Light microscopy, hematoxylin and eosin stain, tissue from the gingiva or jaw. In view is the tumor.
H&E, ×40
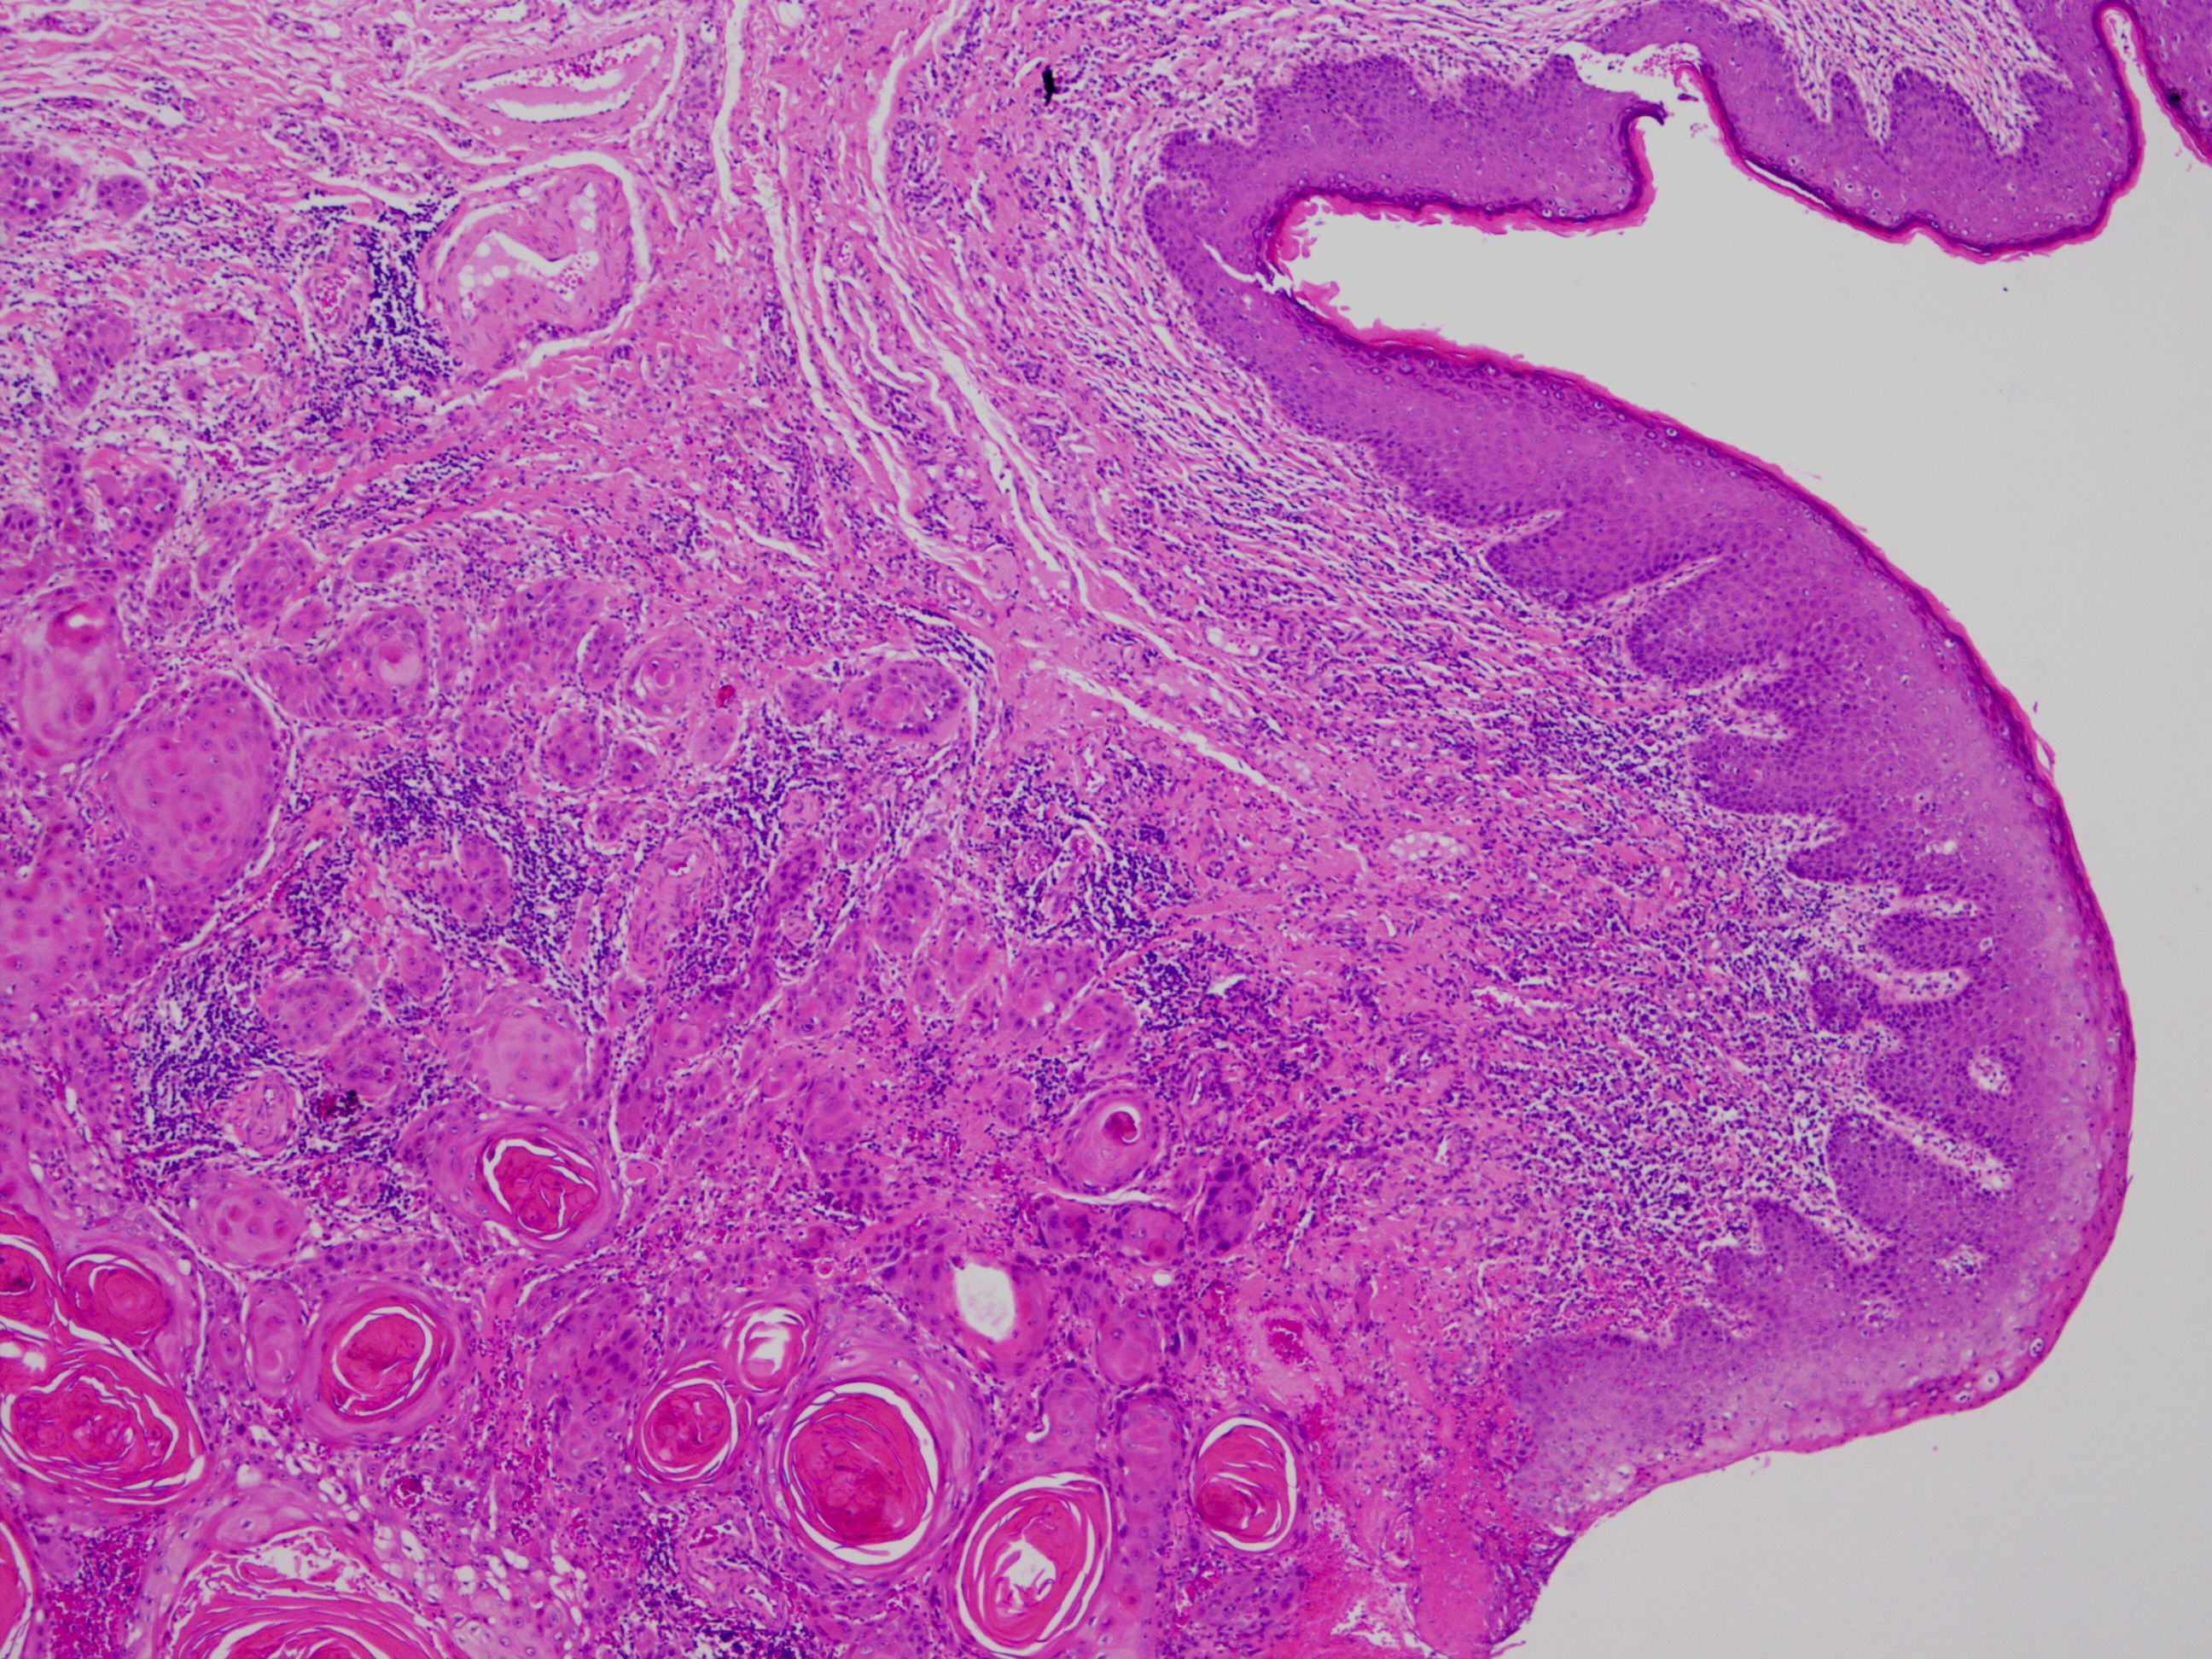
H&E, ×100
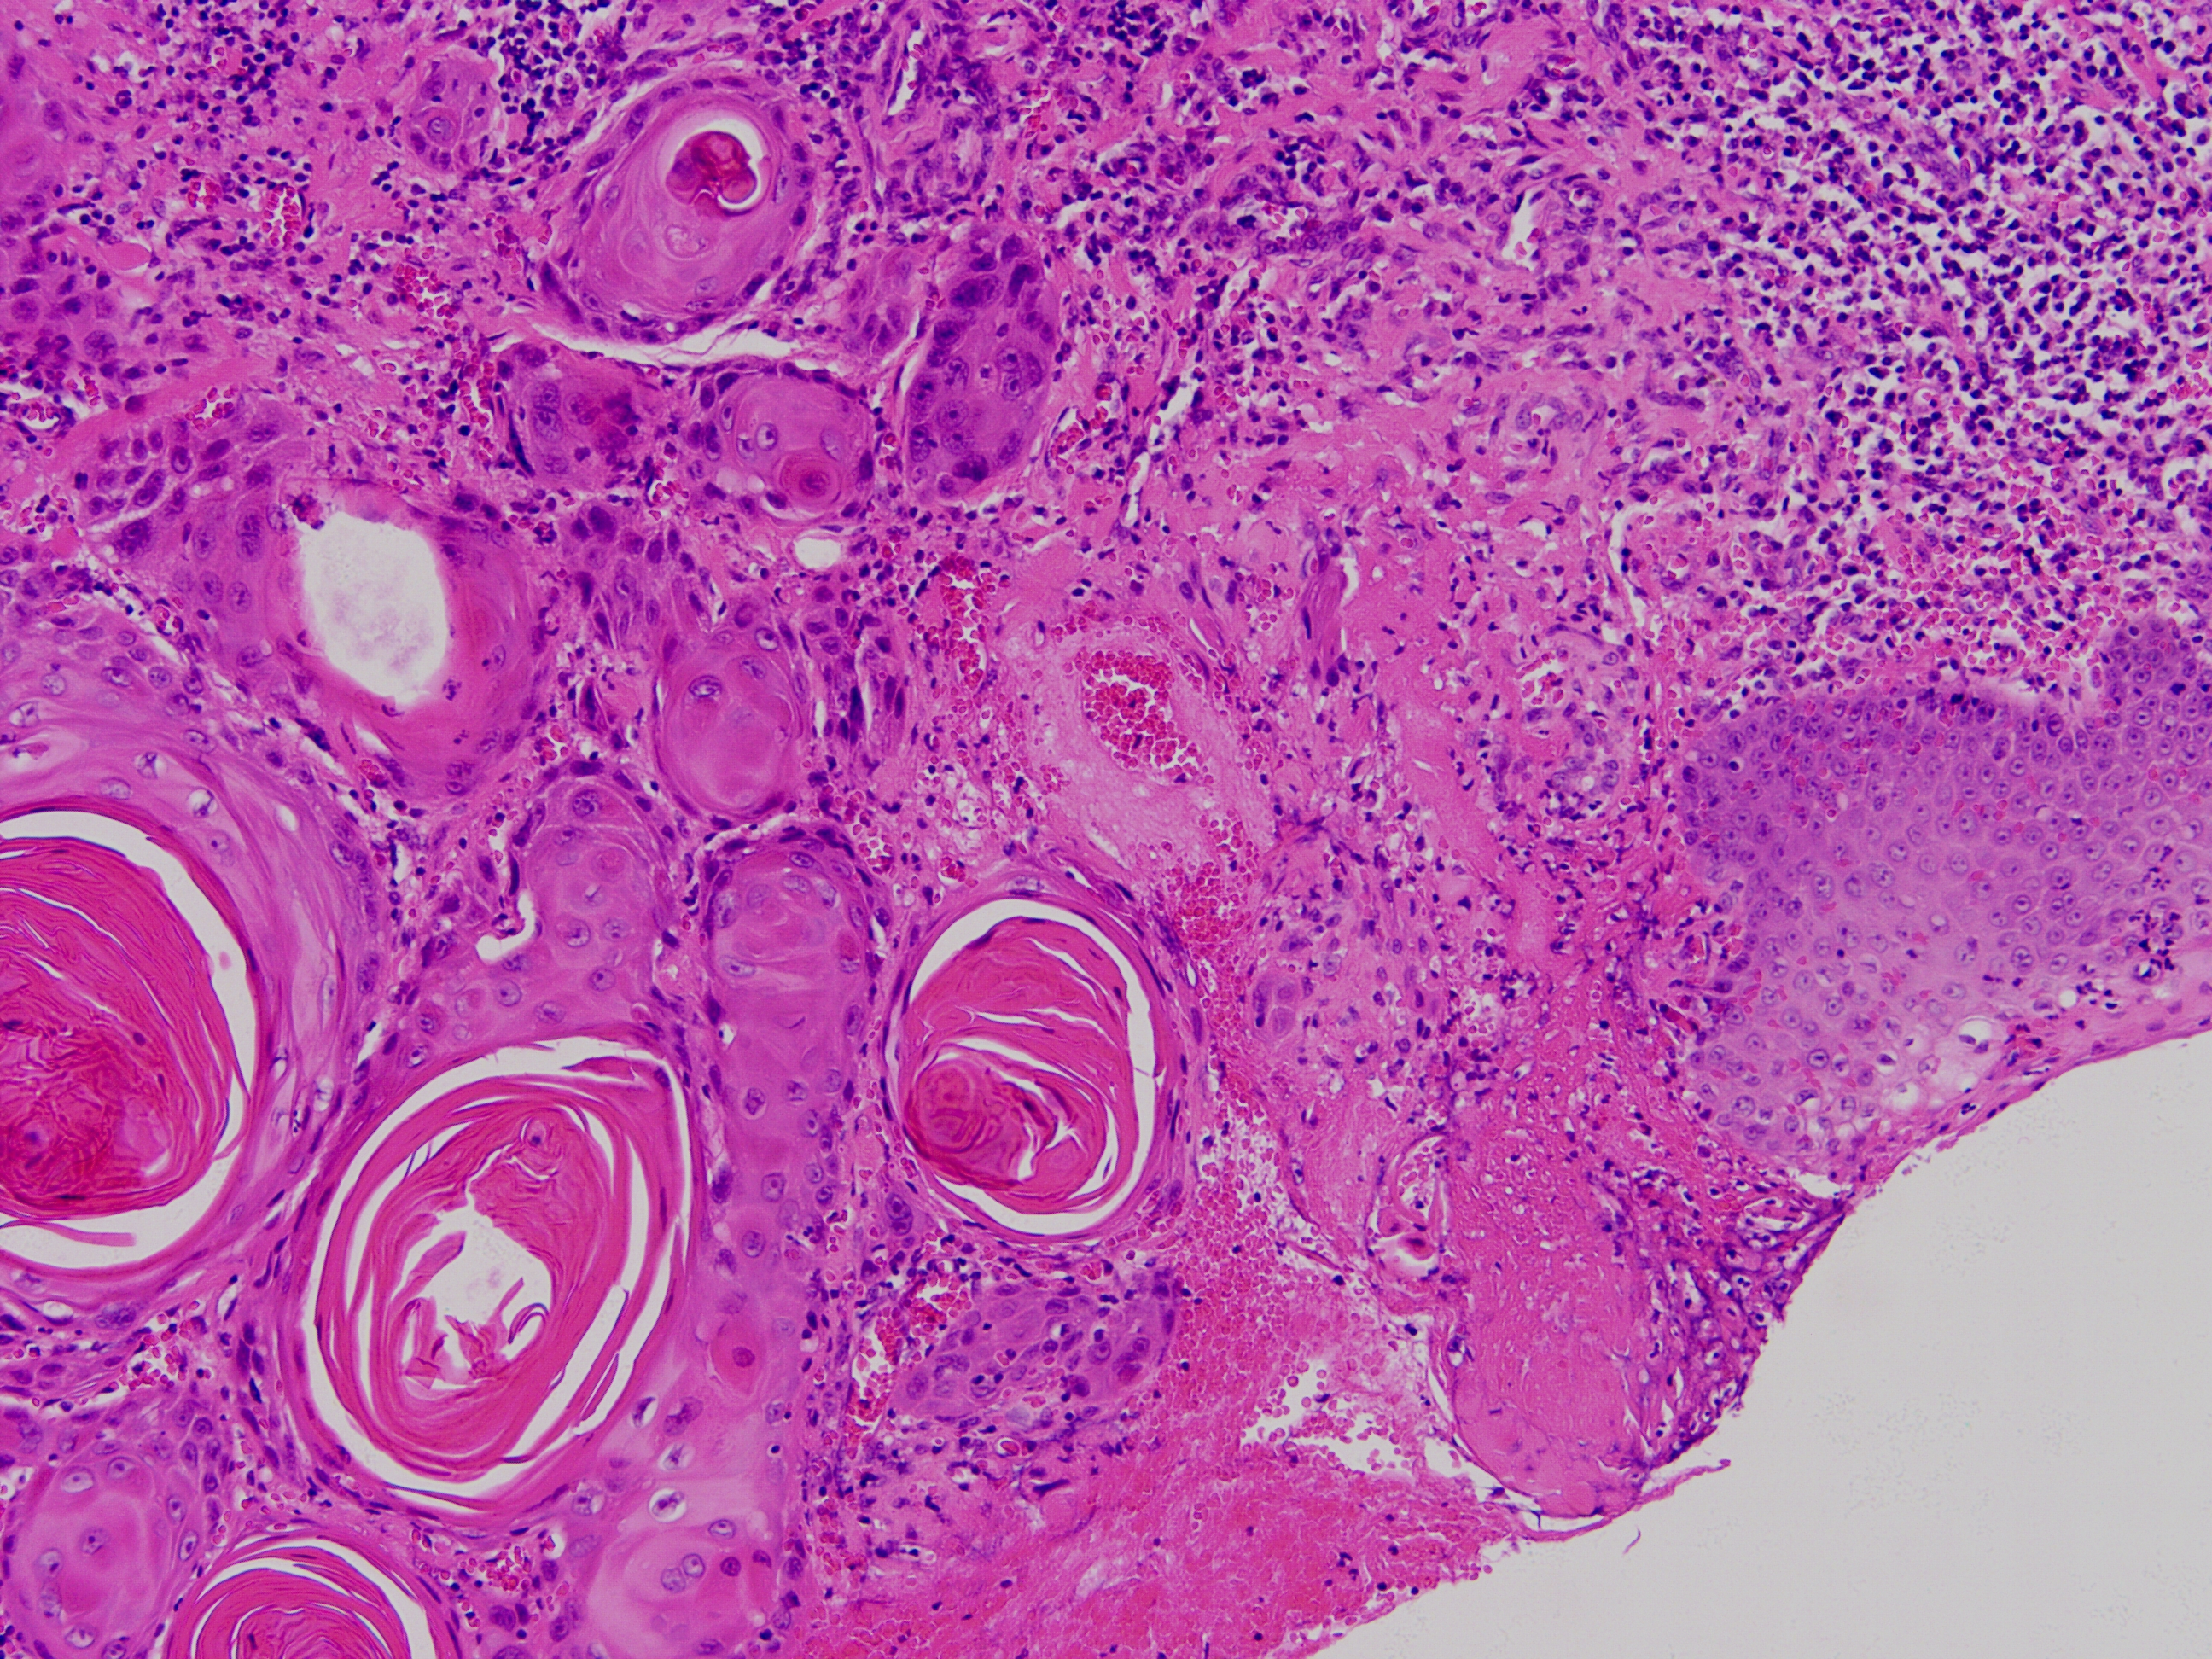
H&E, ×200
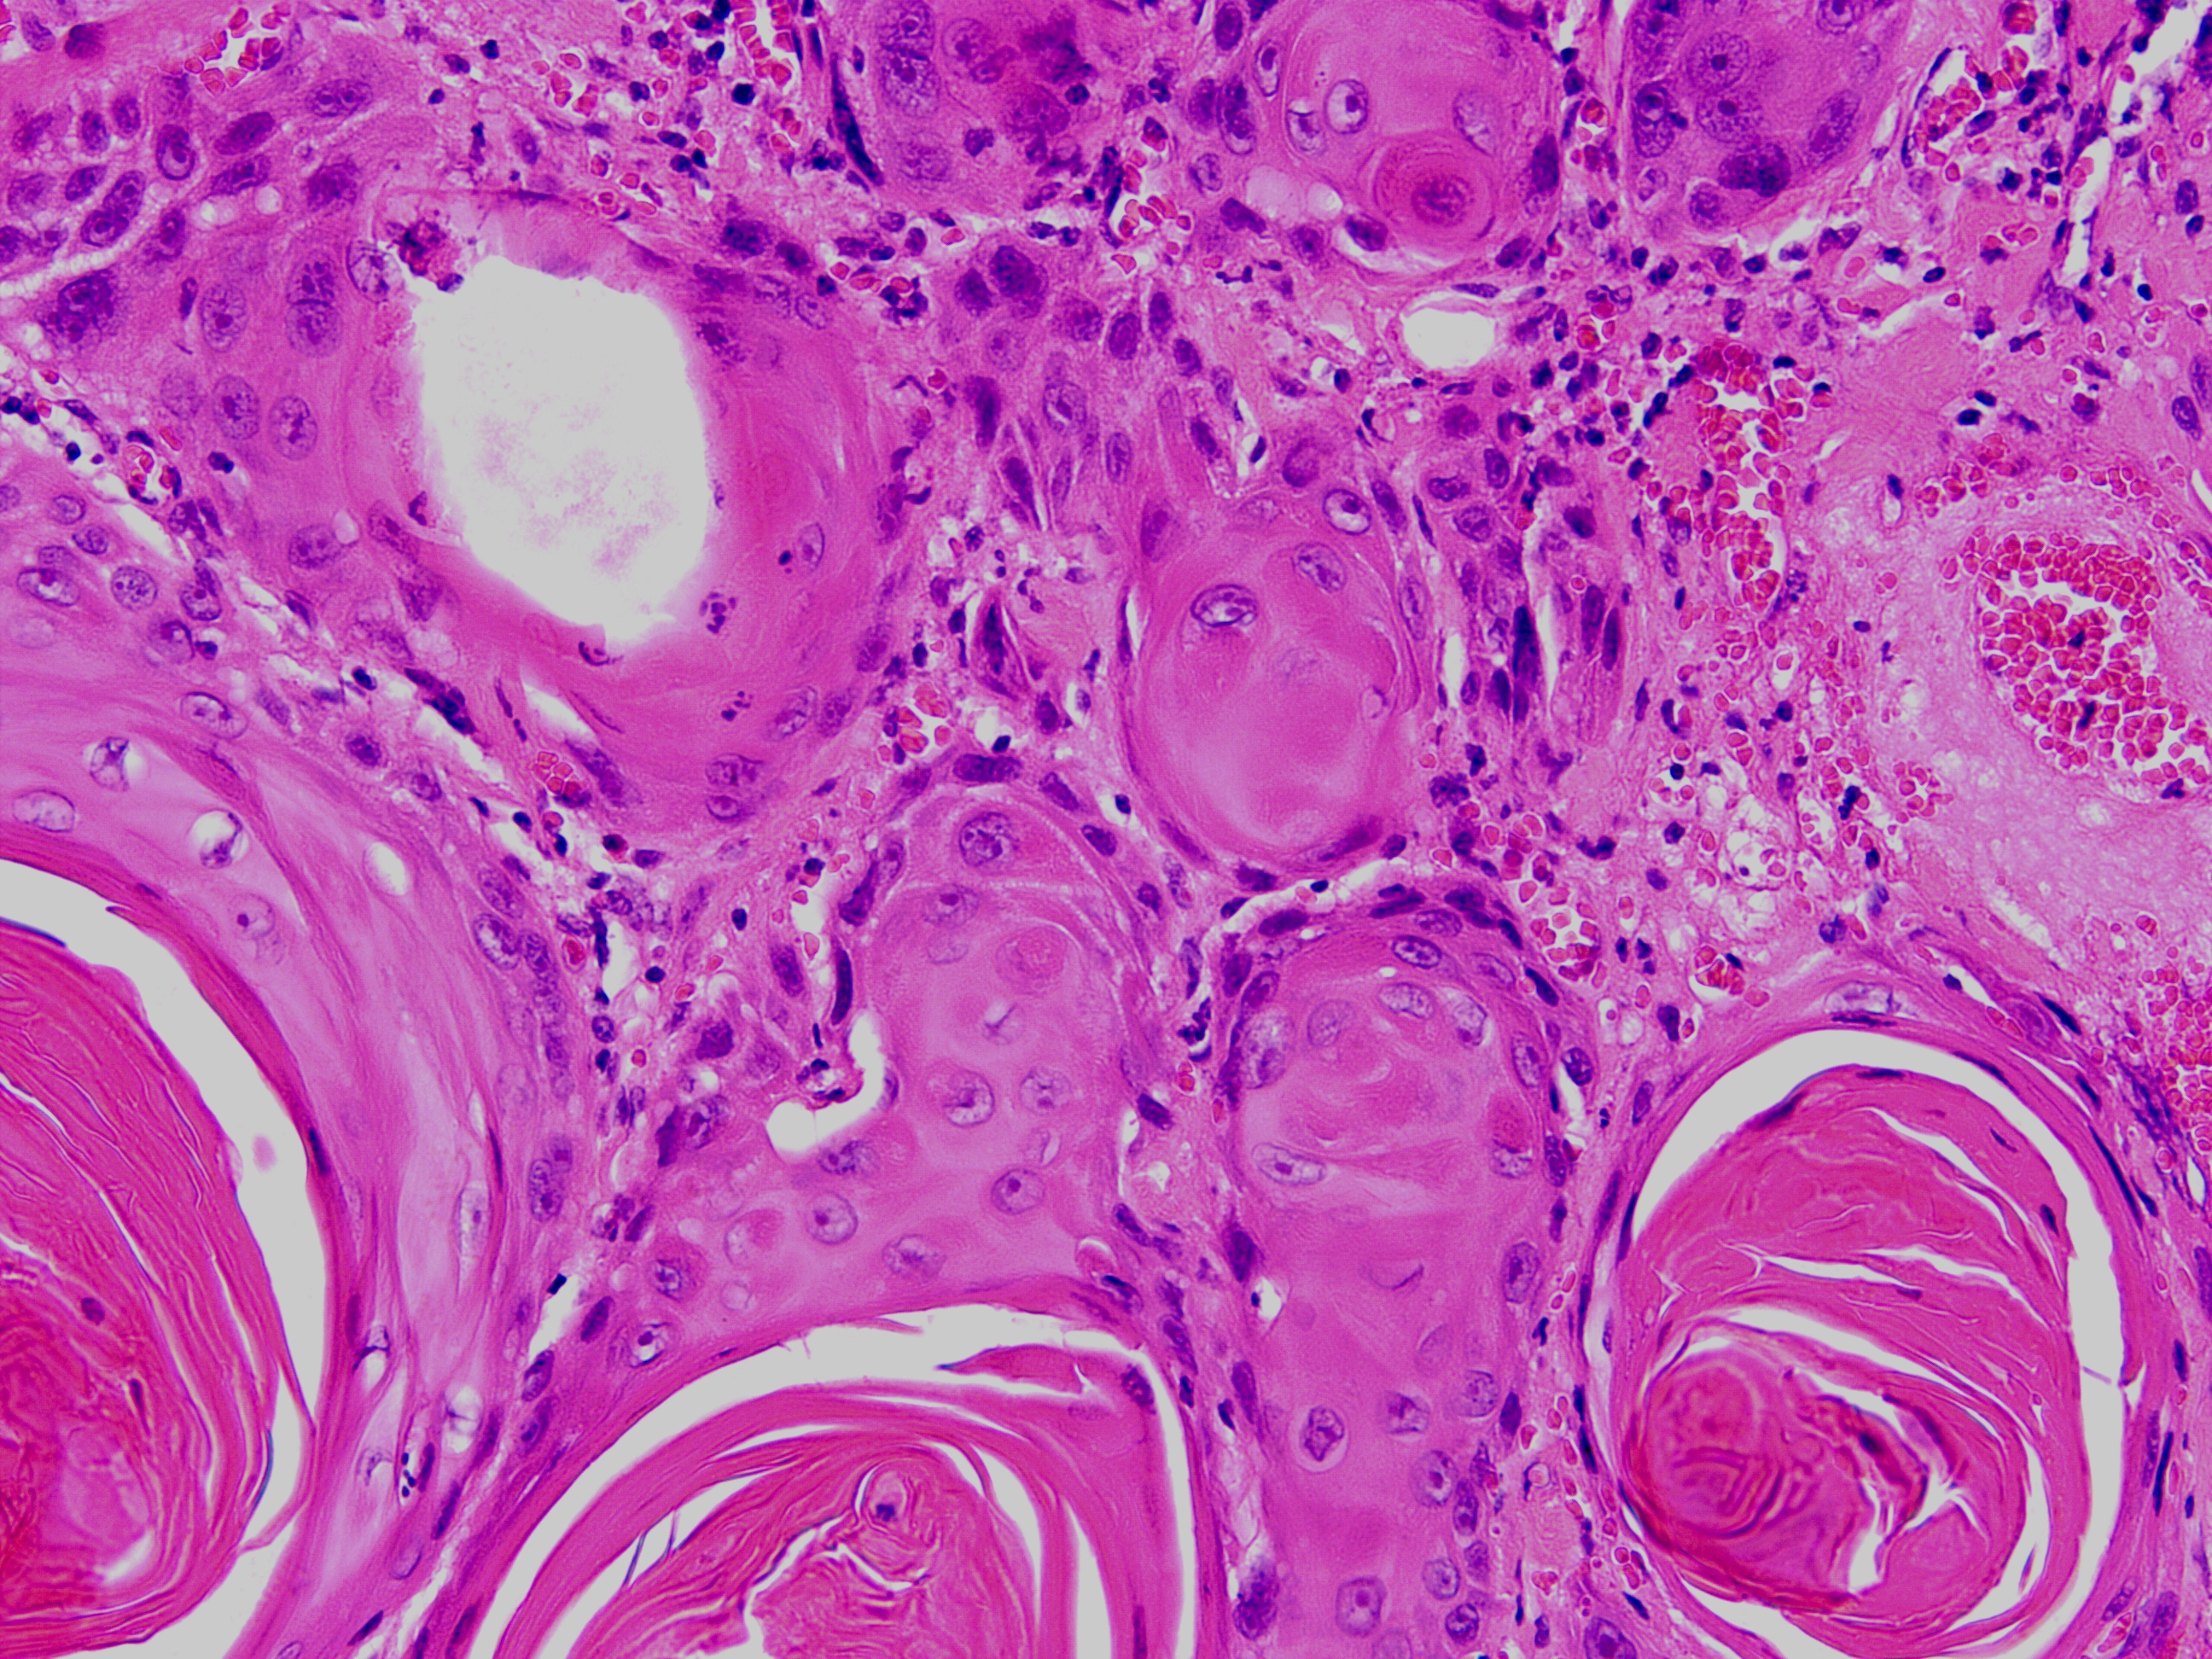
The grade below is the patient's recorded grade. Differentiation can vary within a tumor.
The patient's tumor was reported as squamous cell carcinoma, well differentiated.